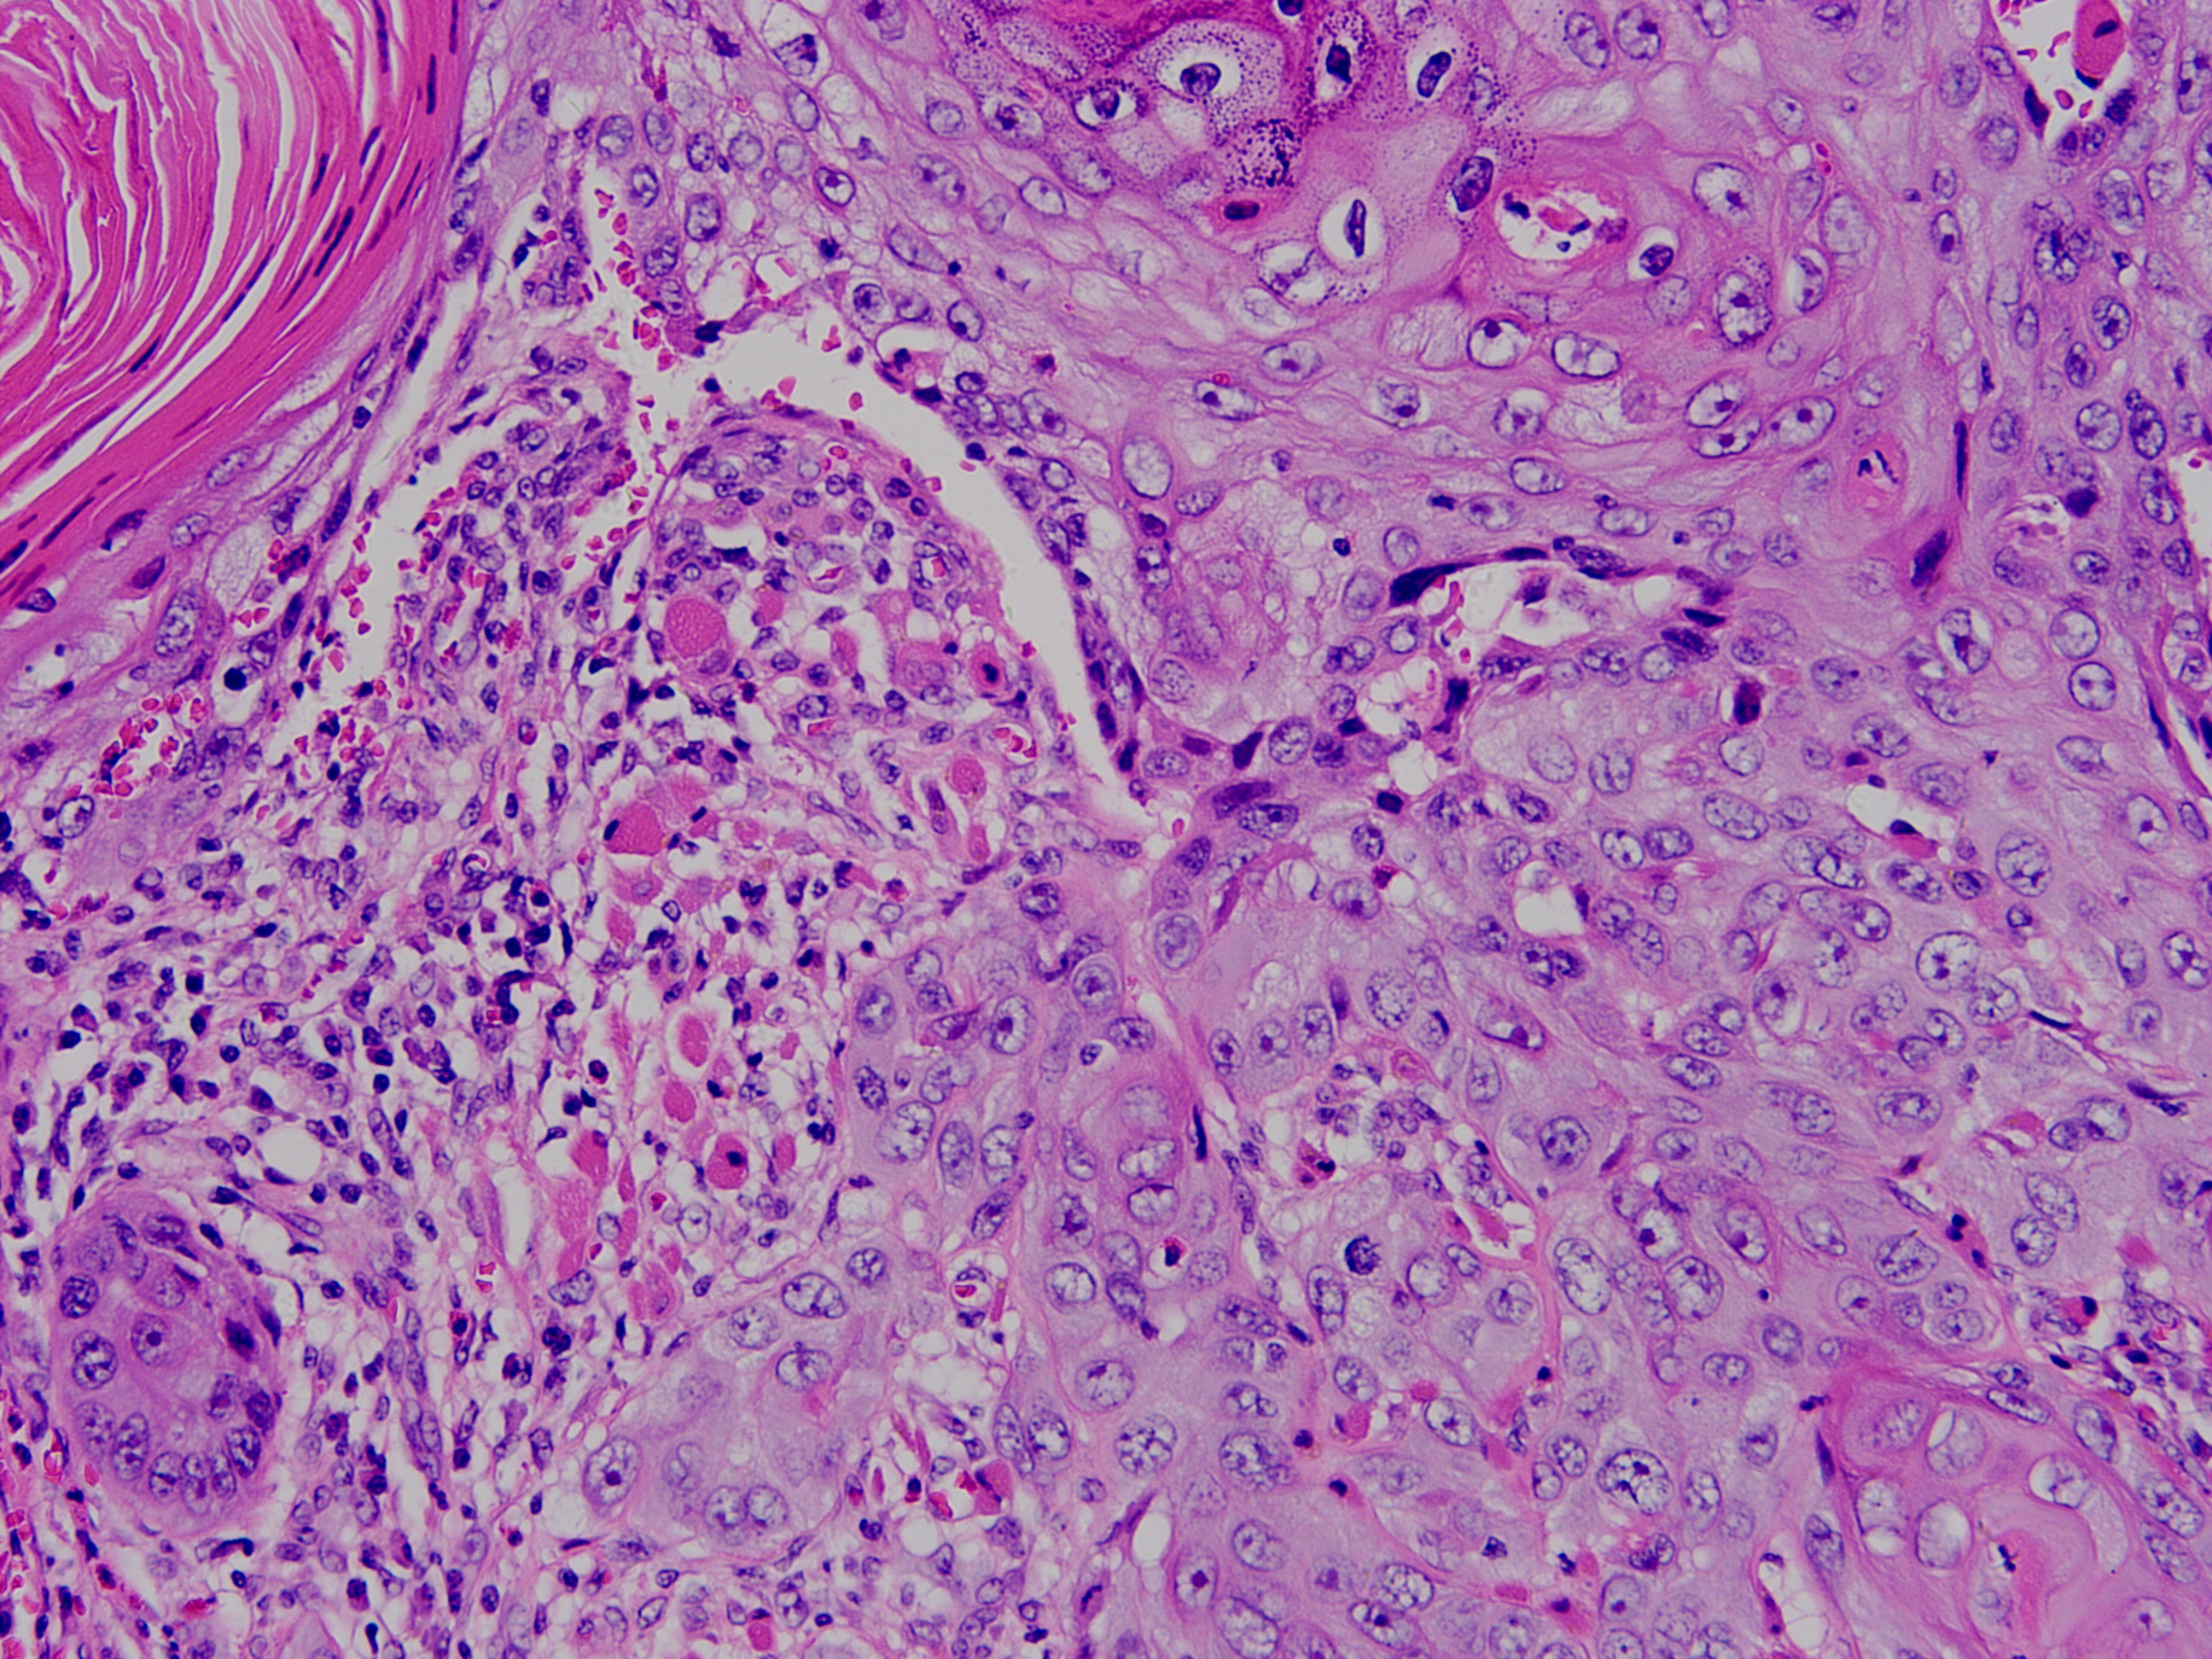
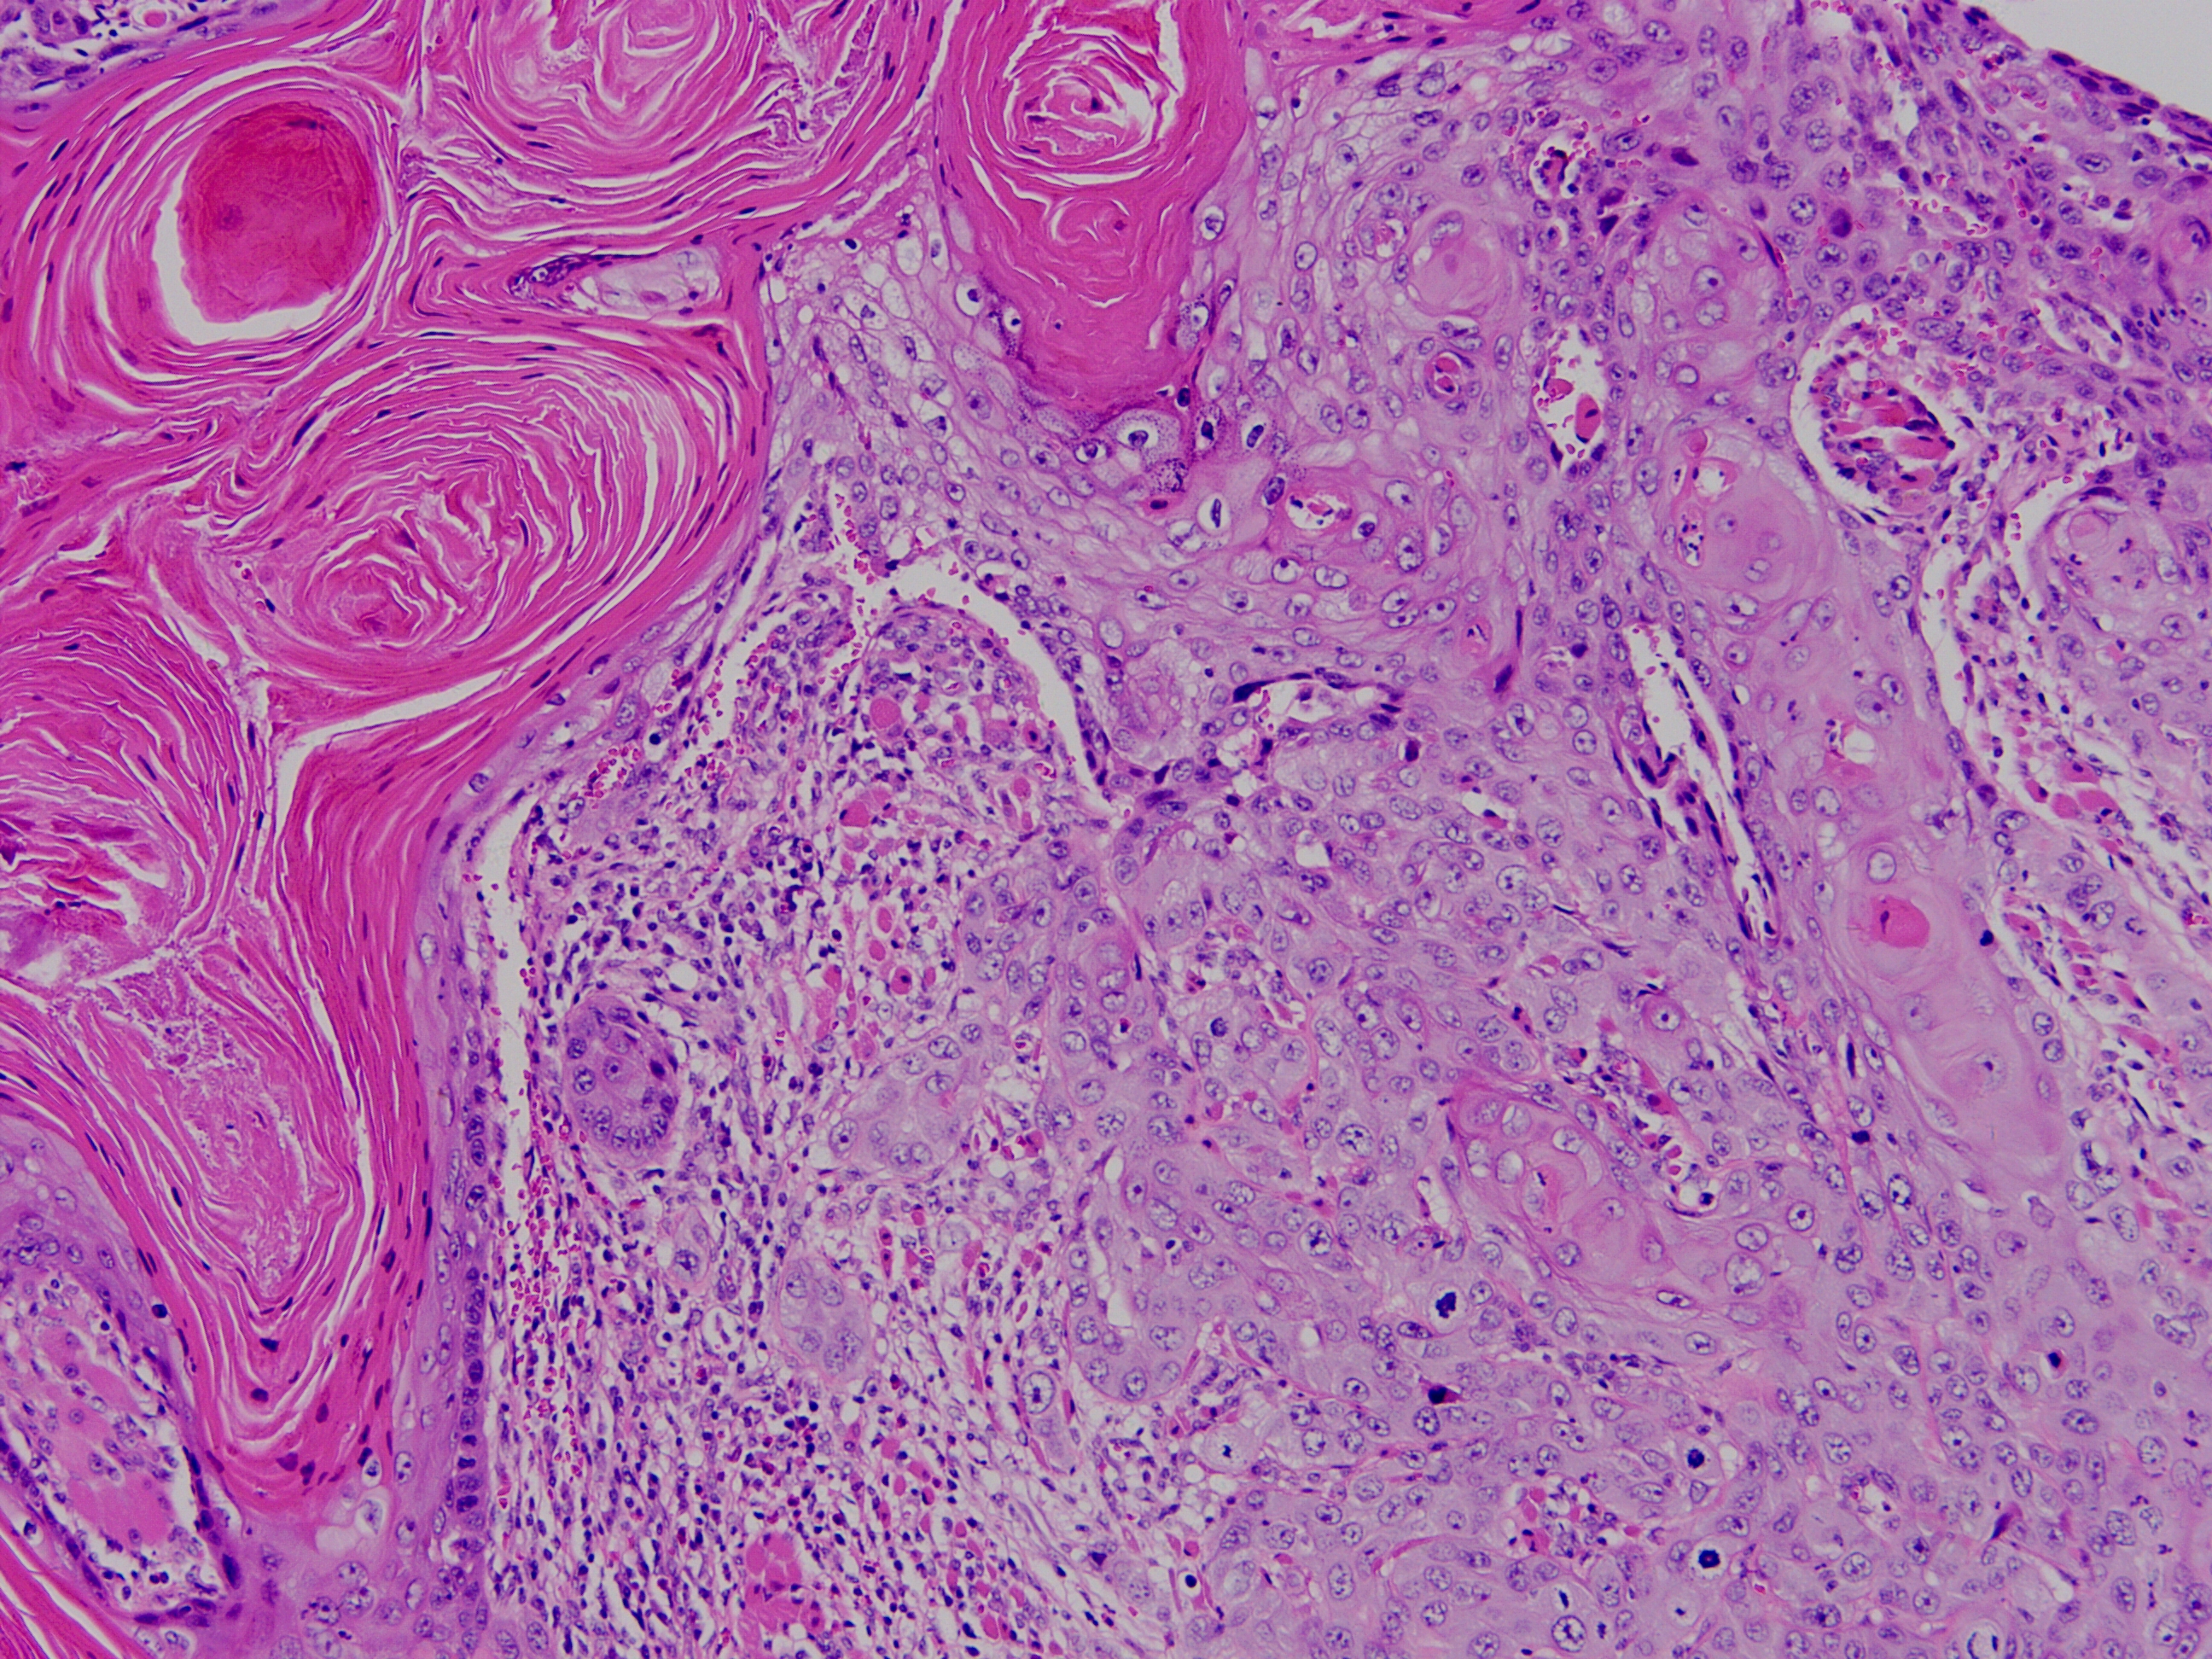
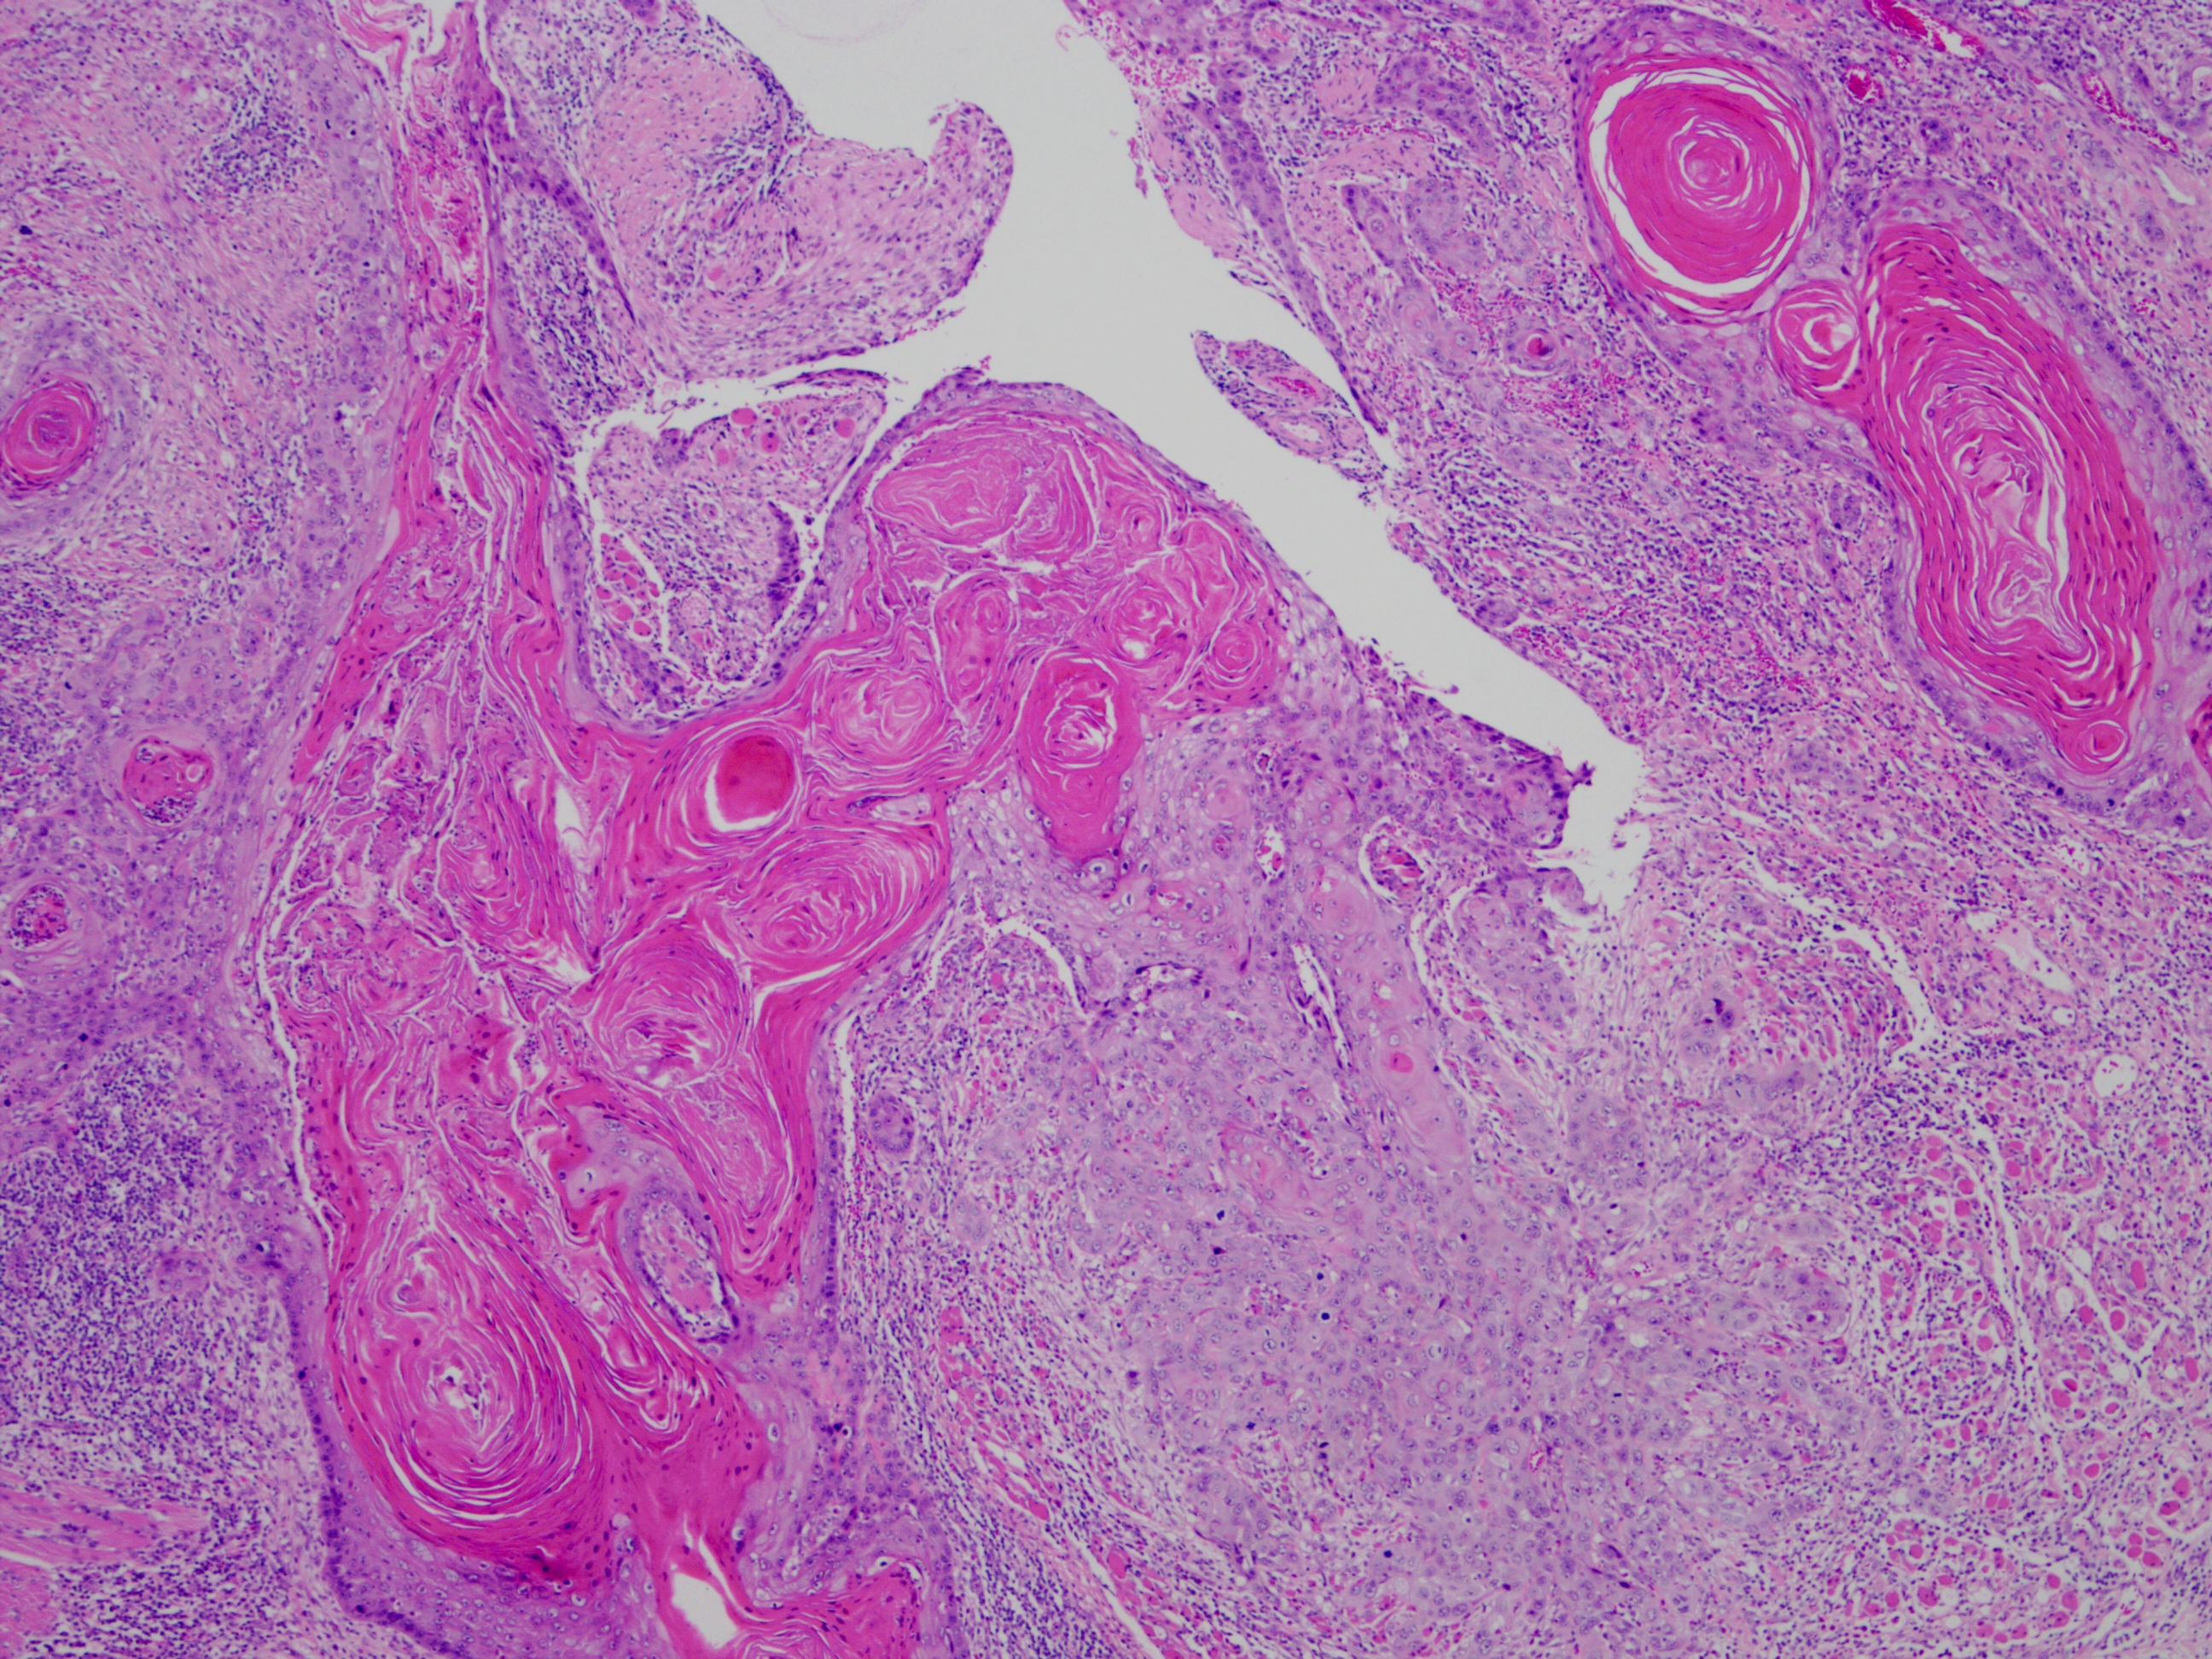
Three views of one area at ×200, ×100 and ×40, in that order: a lesion removed from the tongue, stained with H&E, showing the center of the lesion.
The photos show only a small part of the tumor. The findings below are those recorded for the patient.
Pathology gave a diagnosis of moderately differentiated squamous cell carcinoma of the tongue. There is no record of perineural invasion (PNI), vascular invasion or regional lymph node metastasis. The record gives the resection margin as clear of tumor.